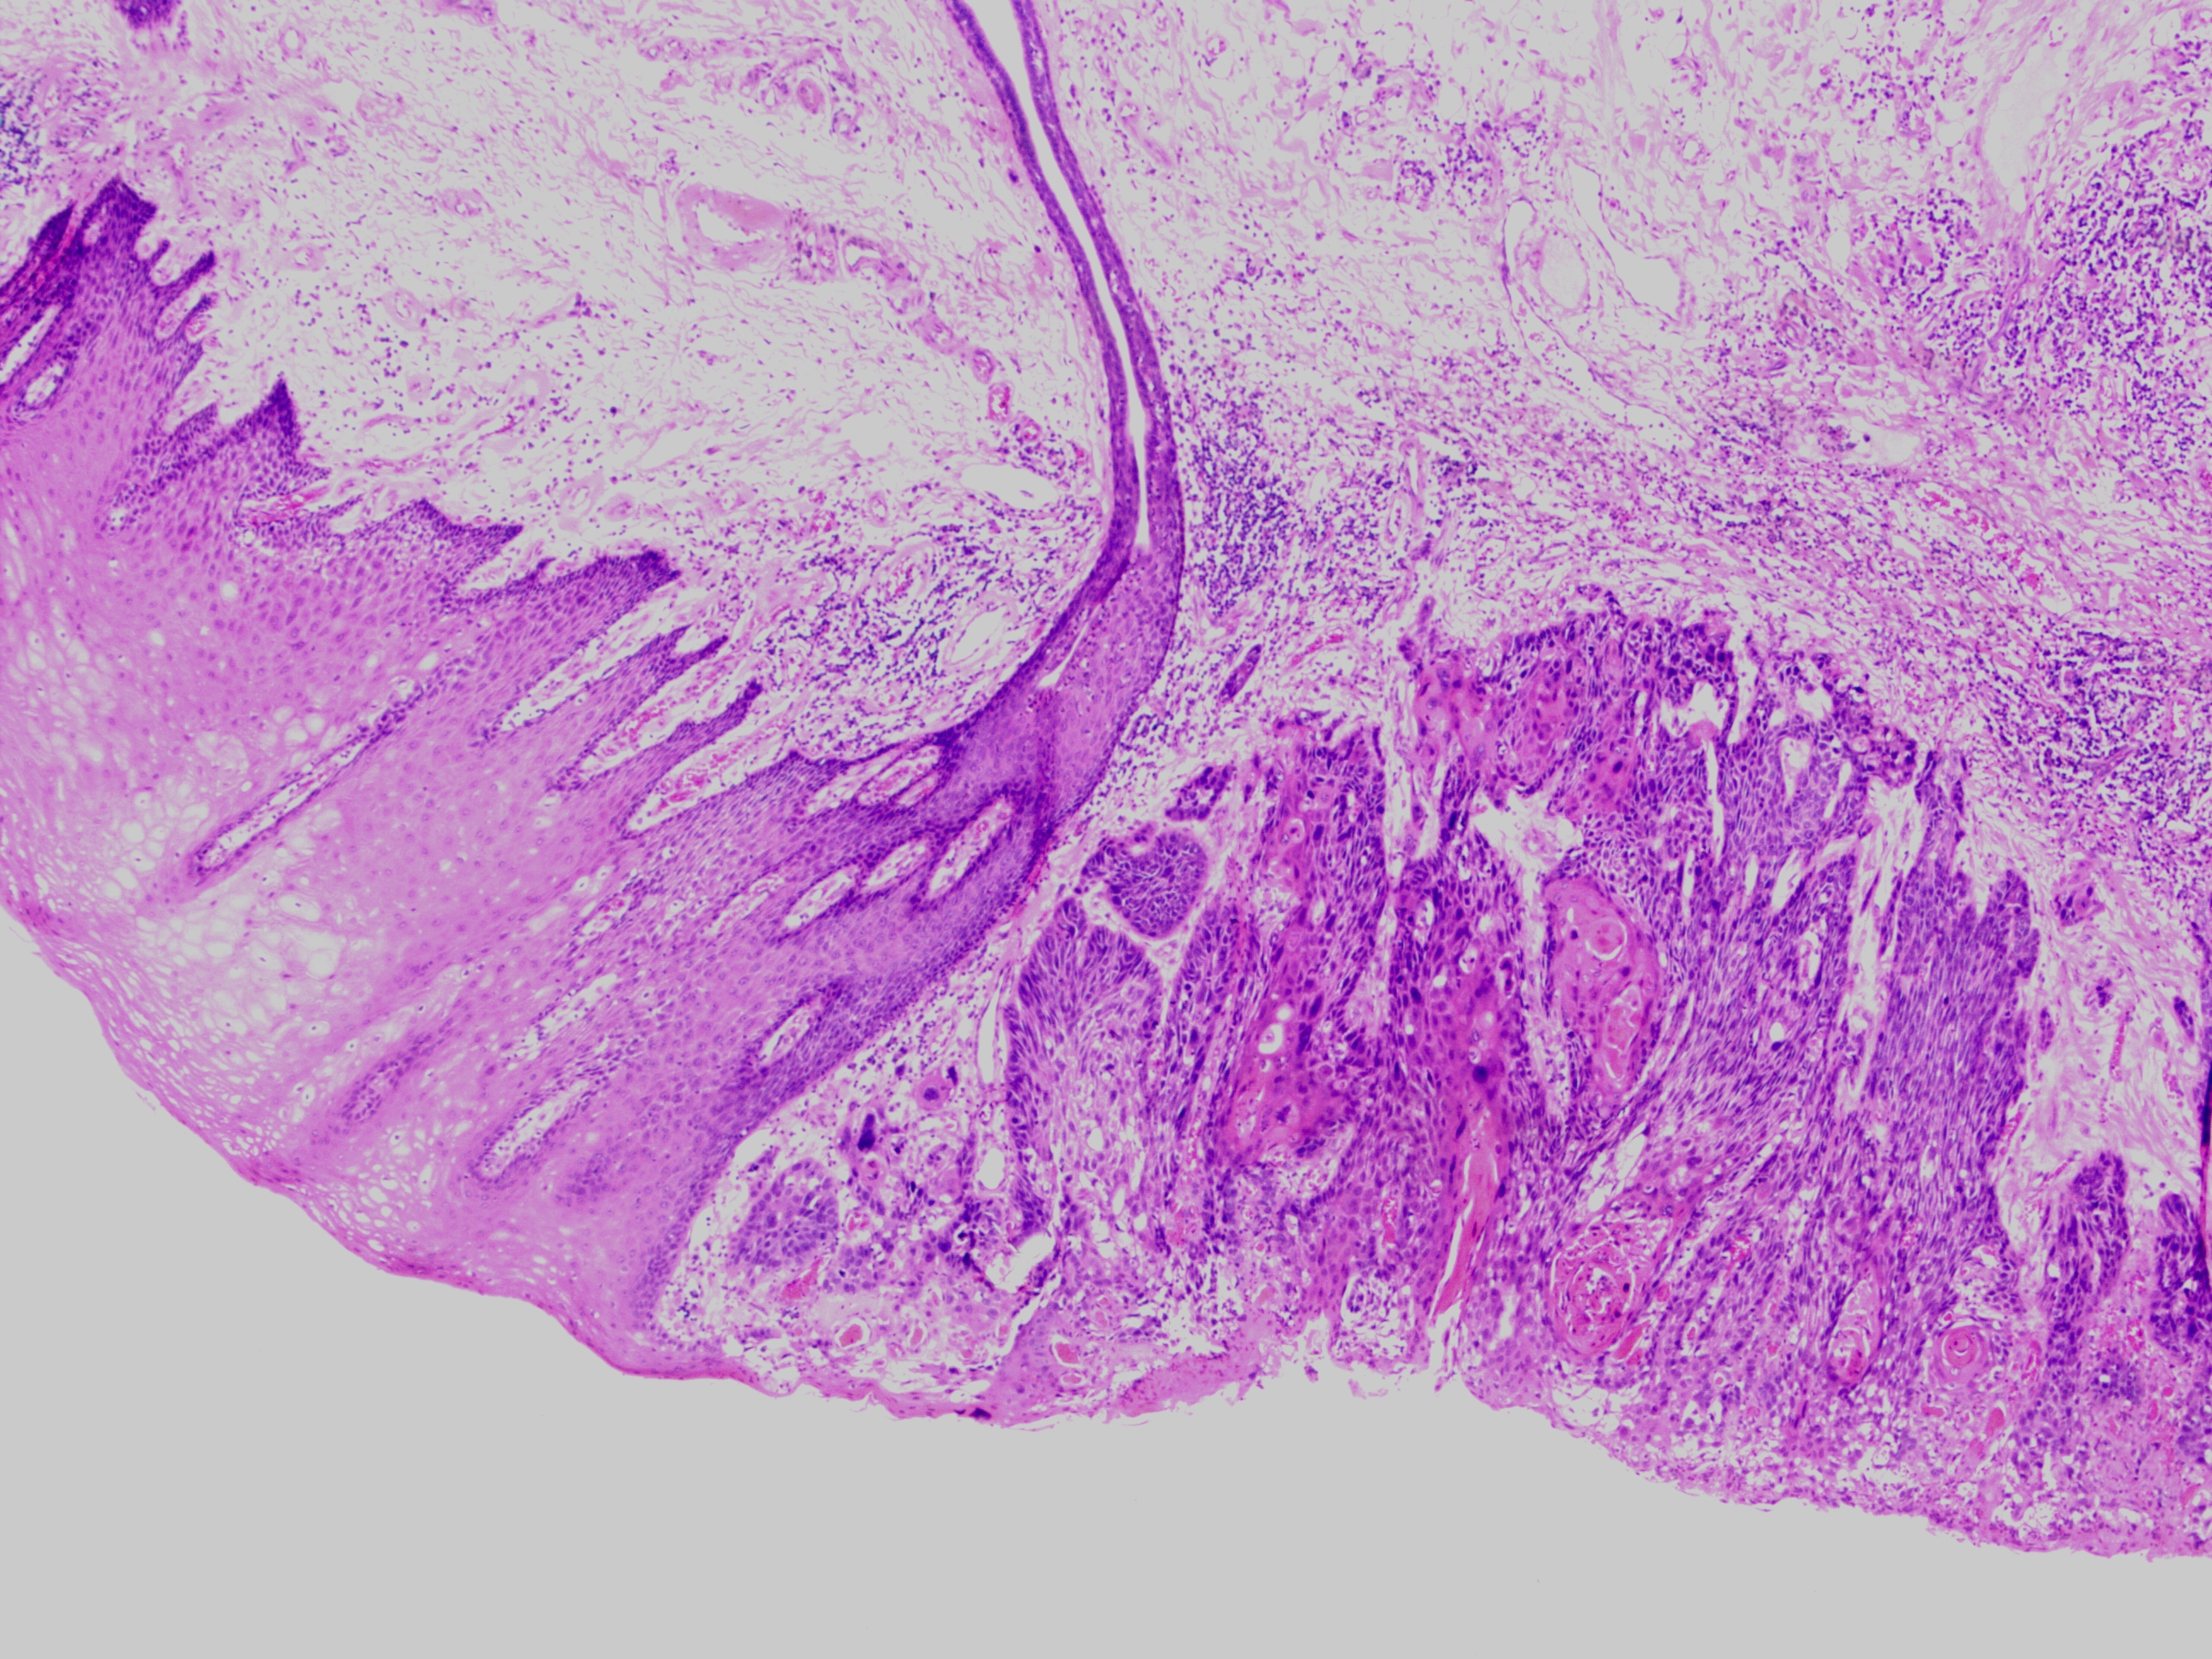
View 1: total magnification 40×.
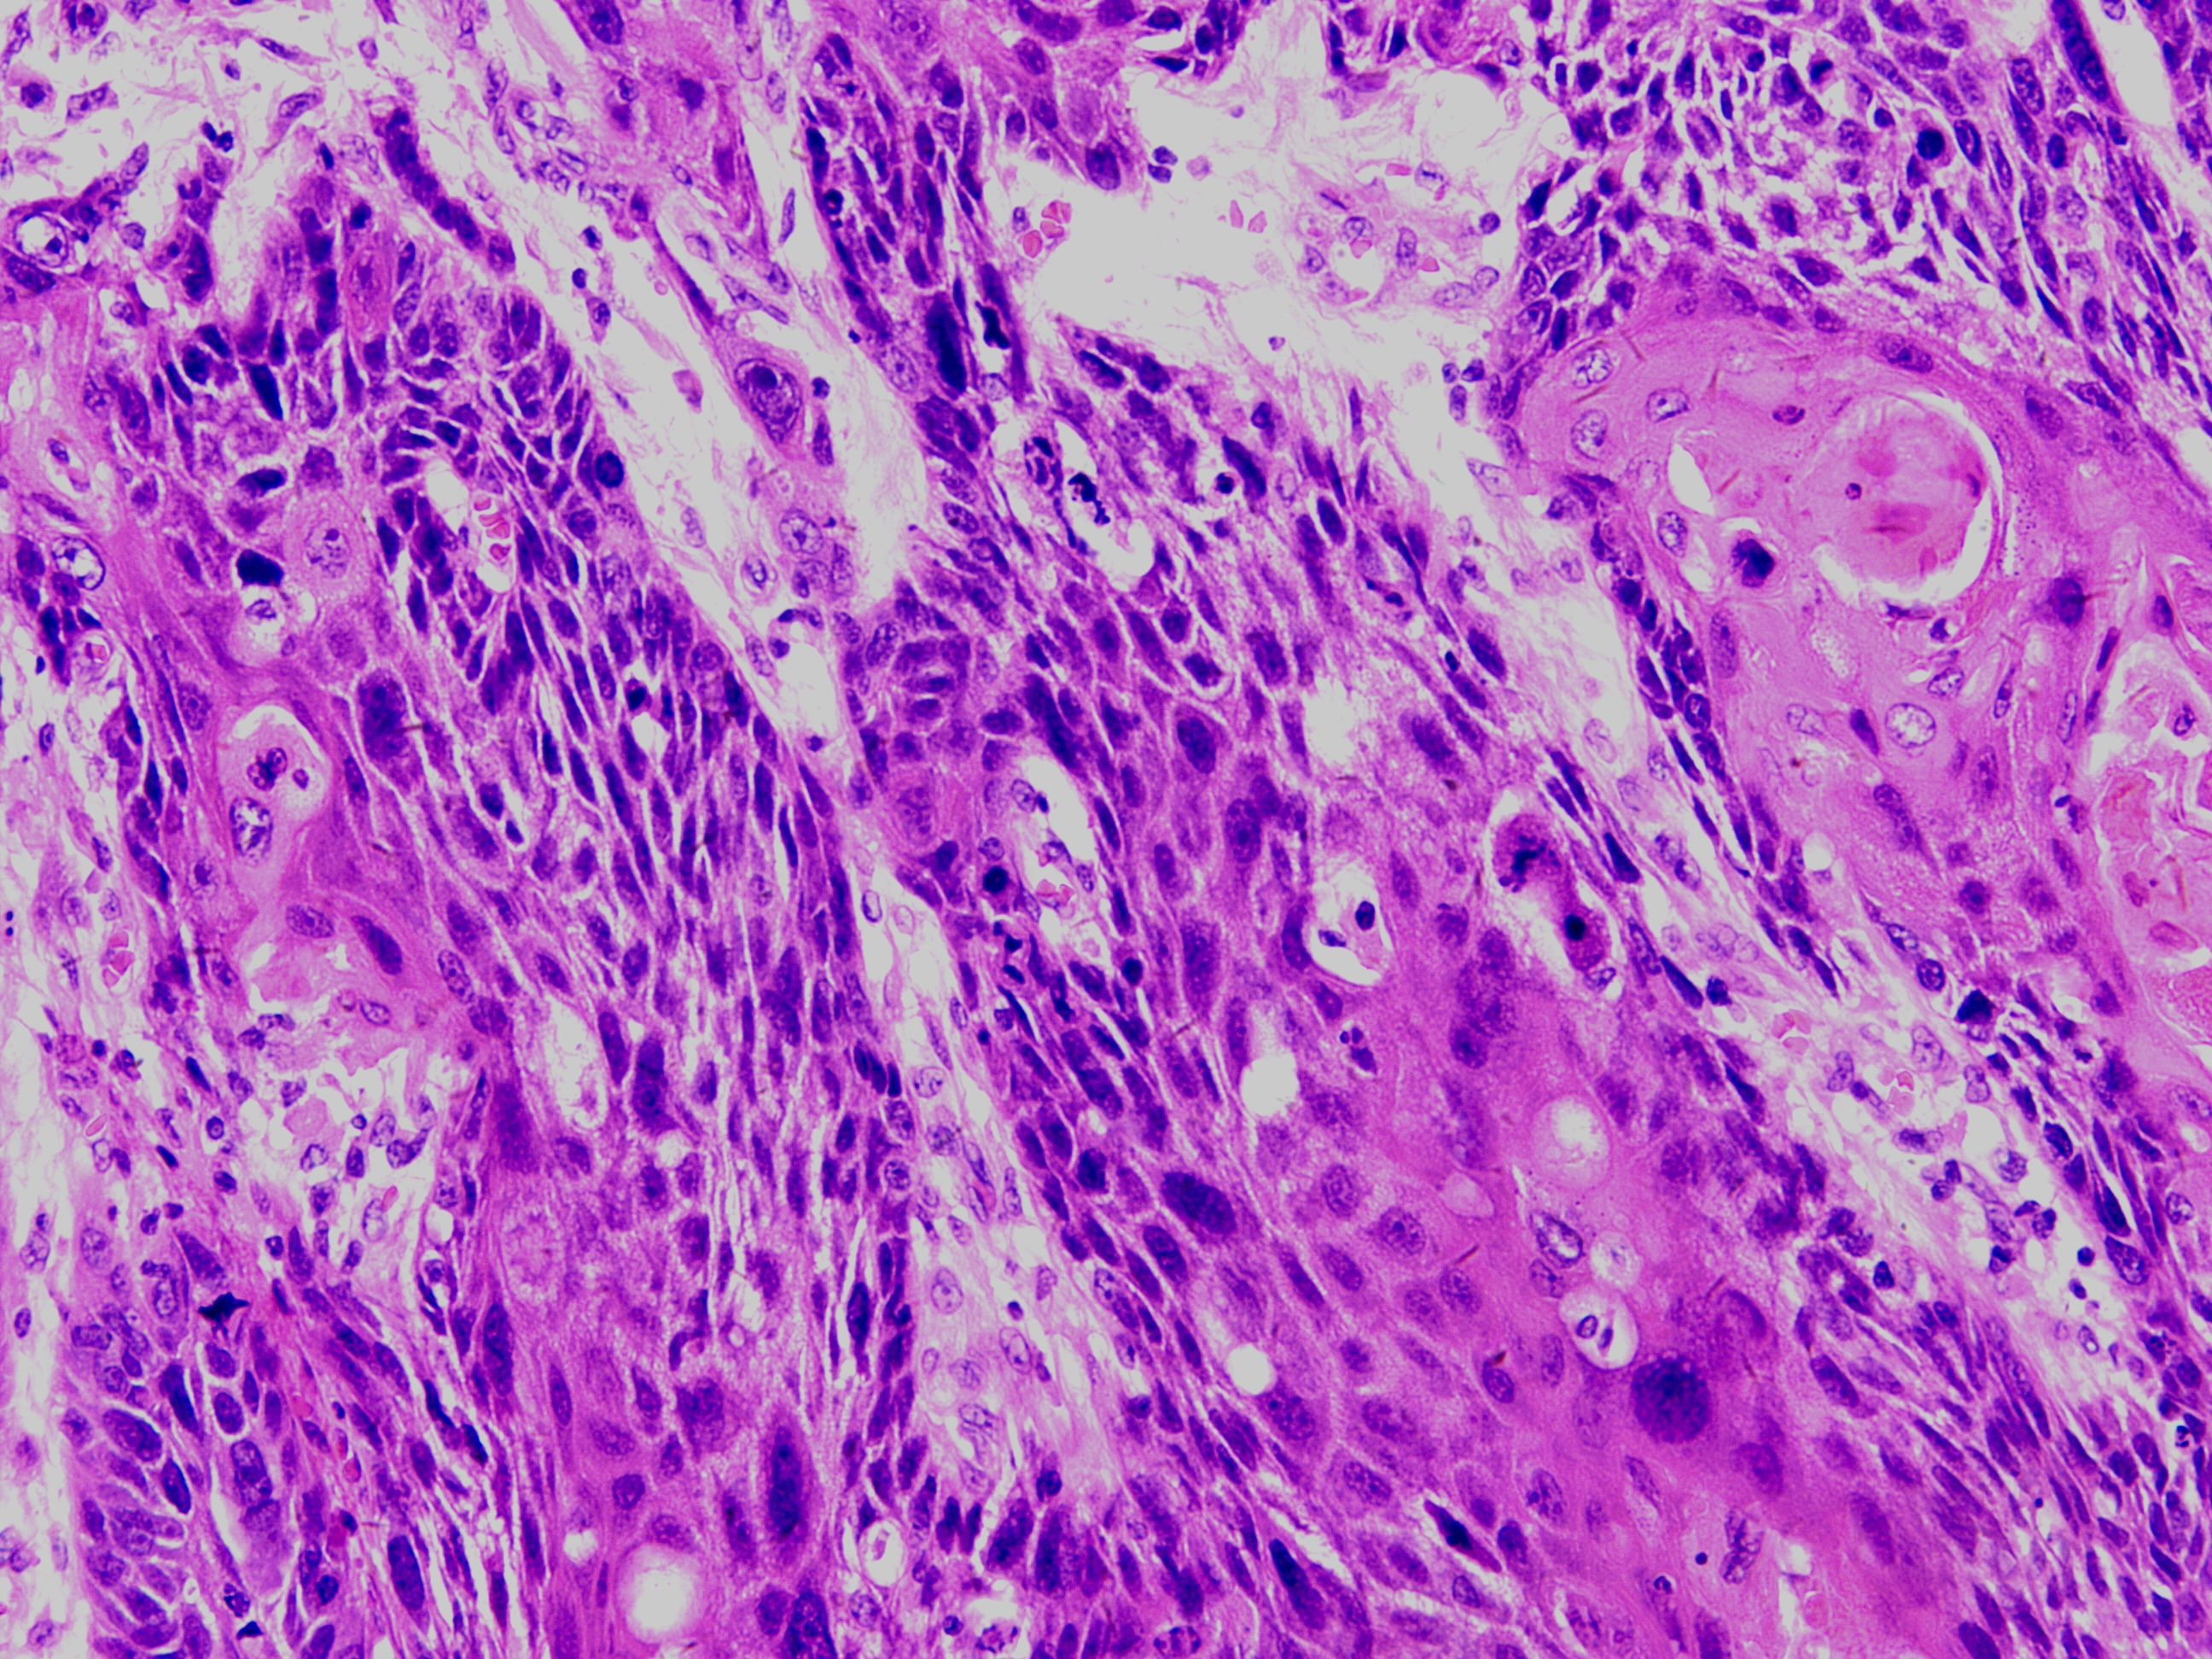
View 2: total magnification 200×.
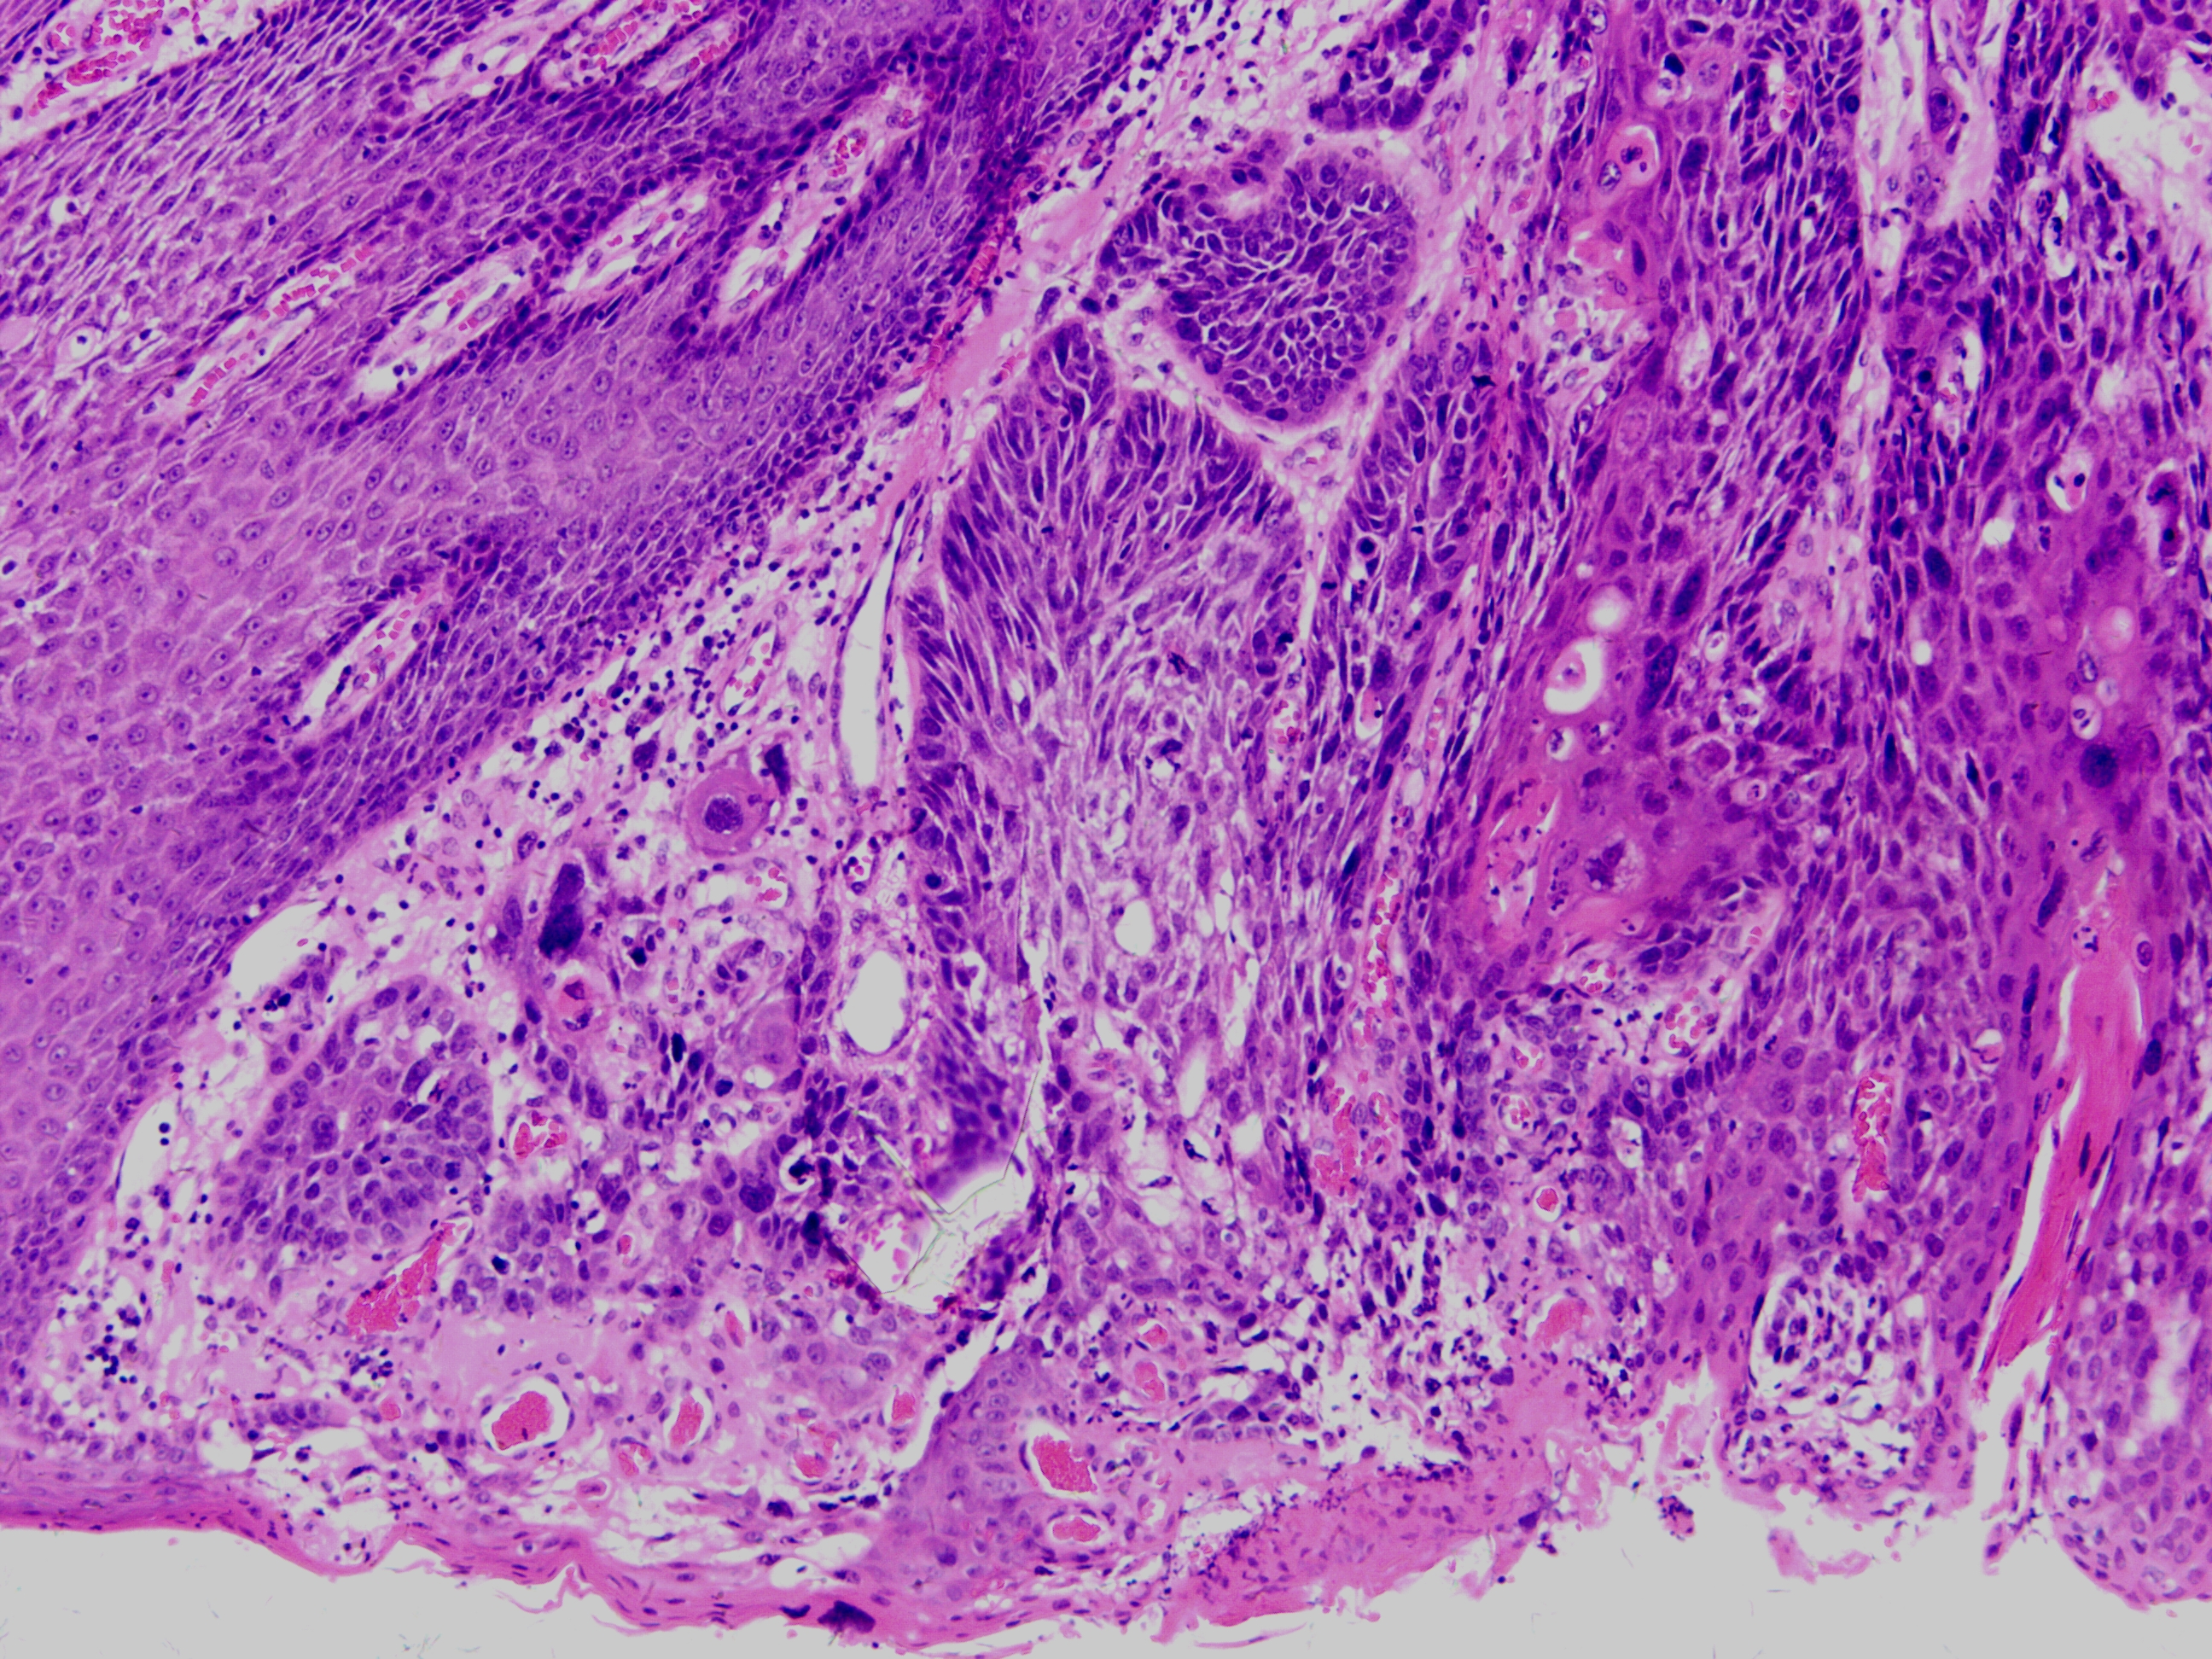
View 3: total magnification 100×.
Histology of a lesion of the gingiva or jaw (H&E). The pathologist photographed the tumor.
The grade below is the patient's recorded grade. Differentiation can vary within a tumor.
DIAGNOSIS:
Poorly differentiated squamous cell carcinoma (G3).